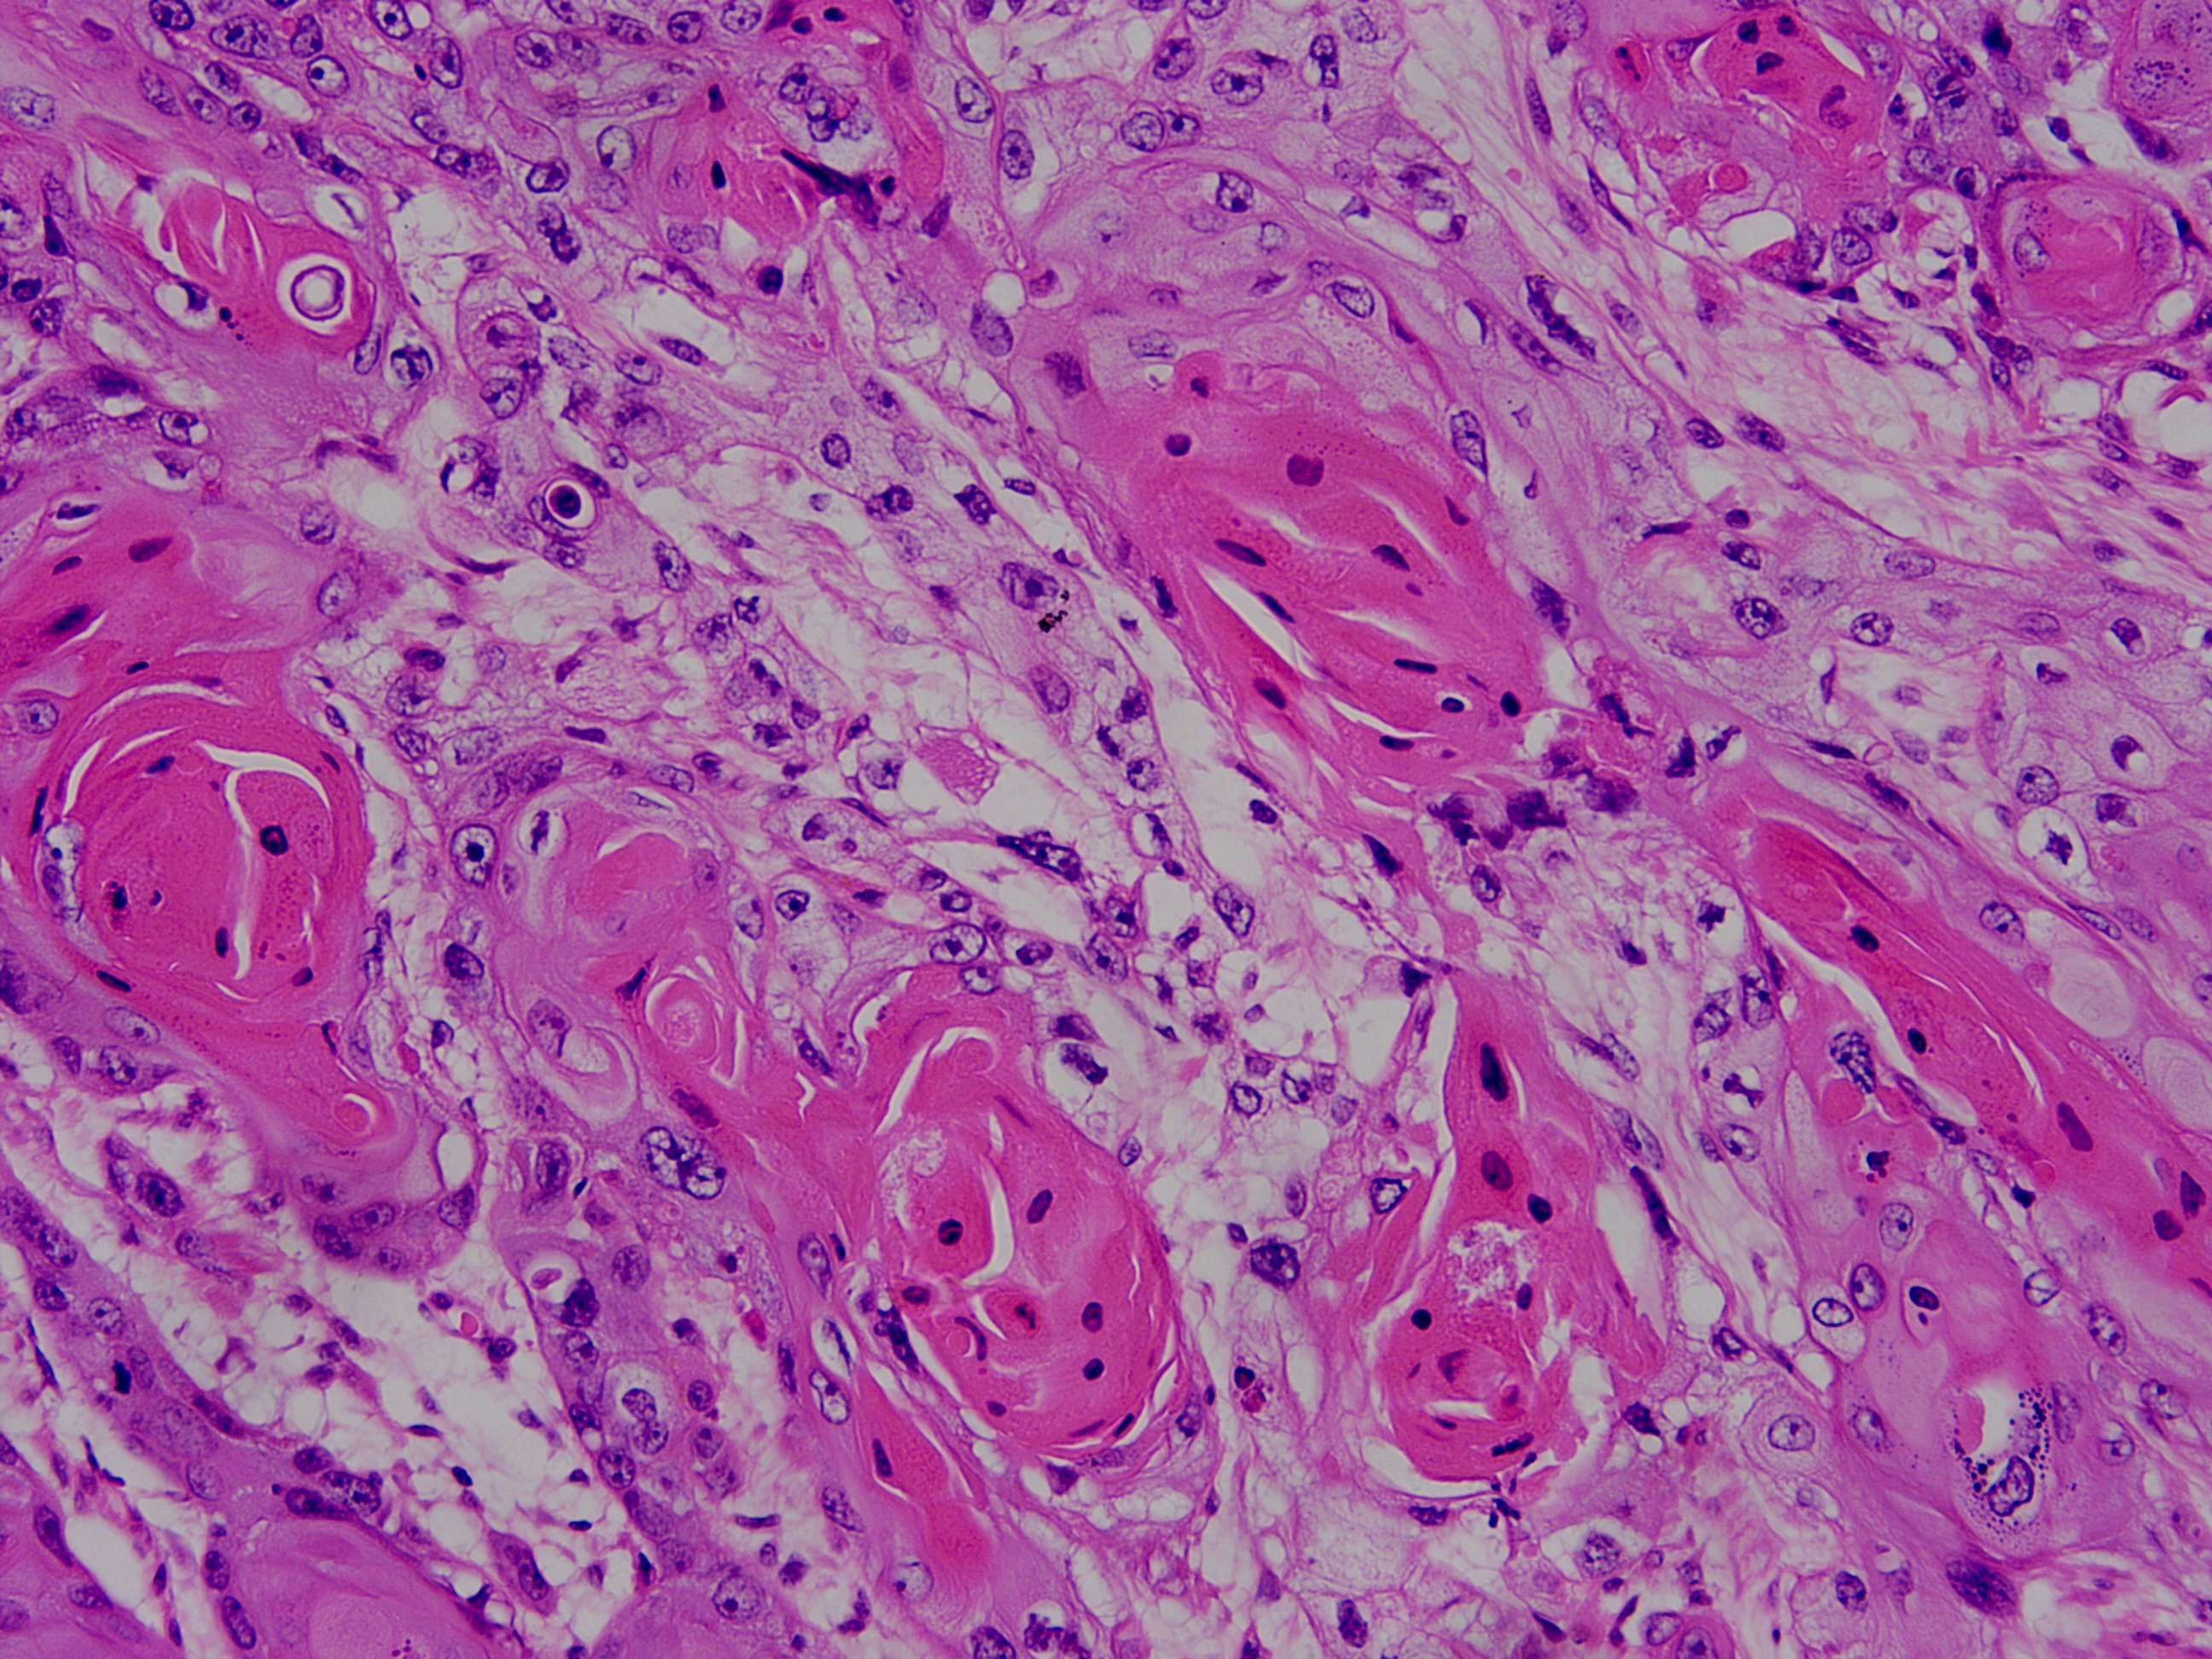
Image 1: H&E stain, 20× objective.
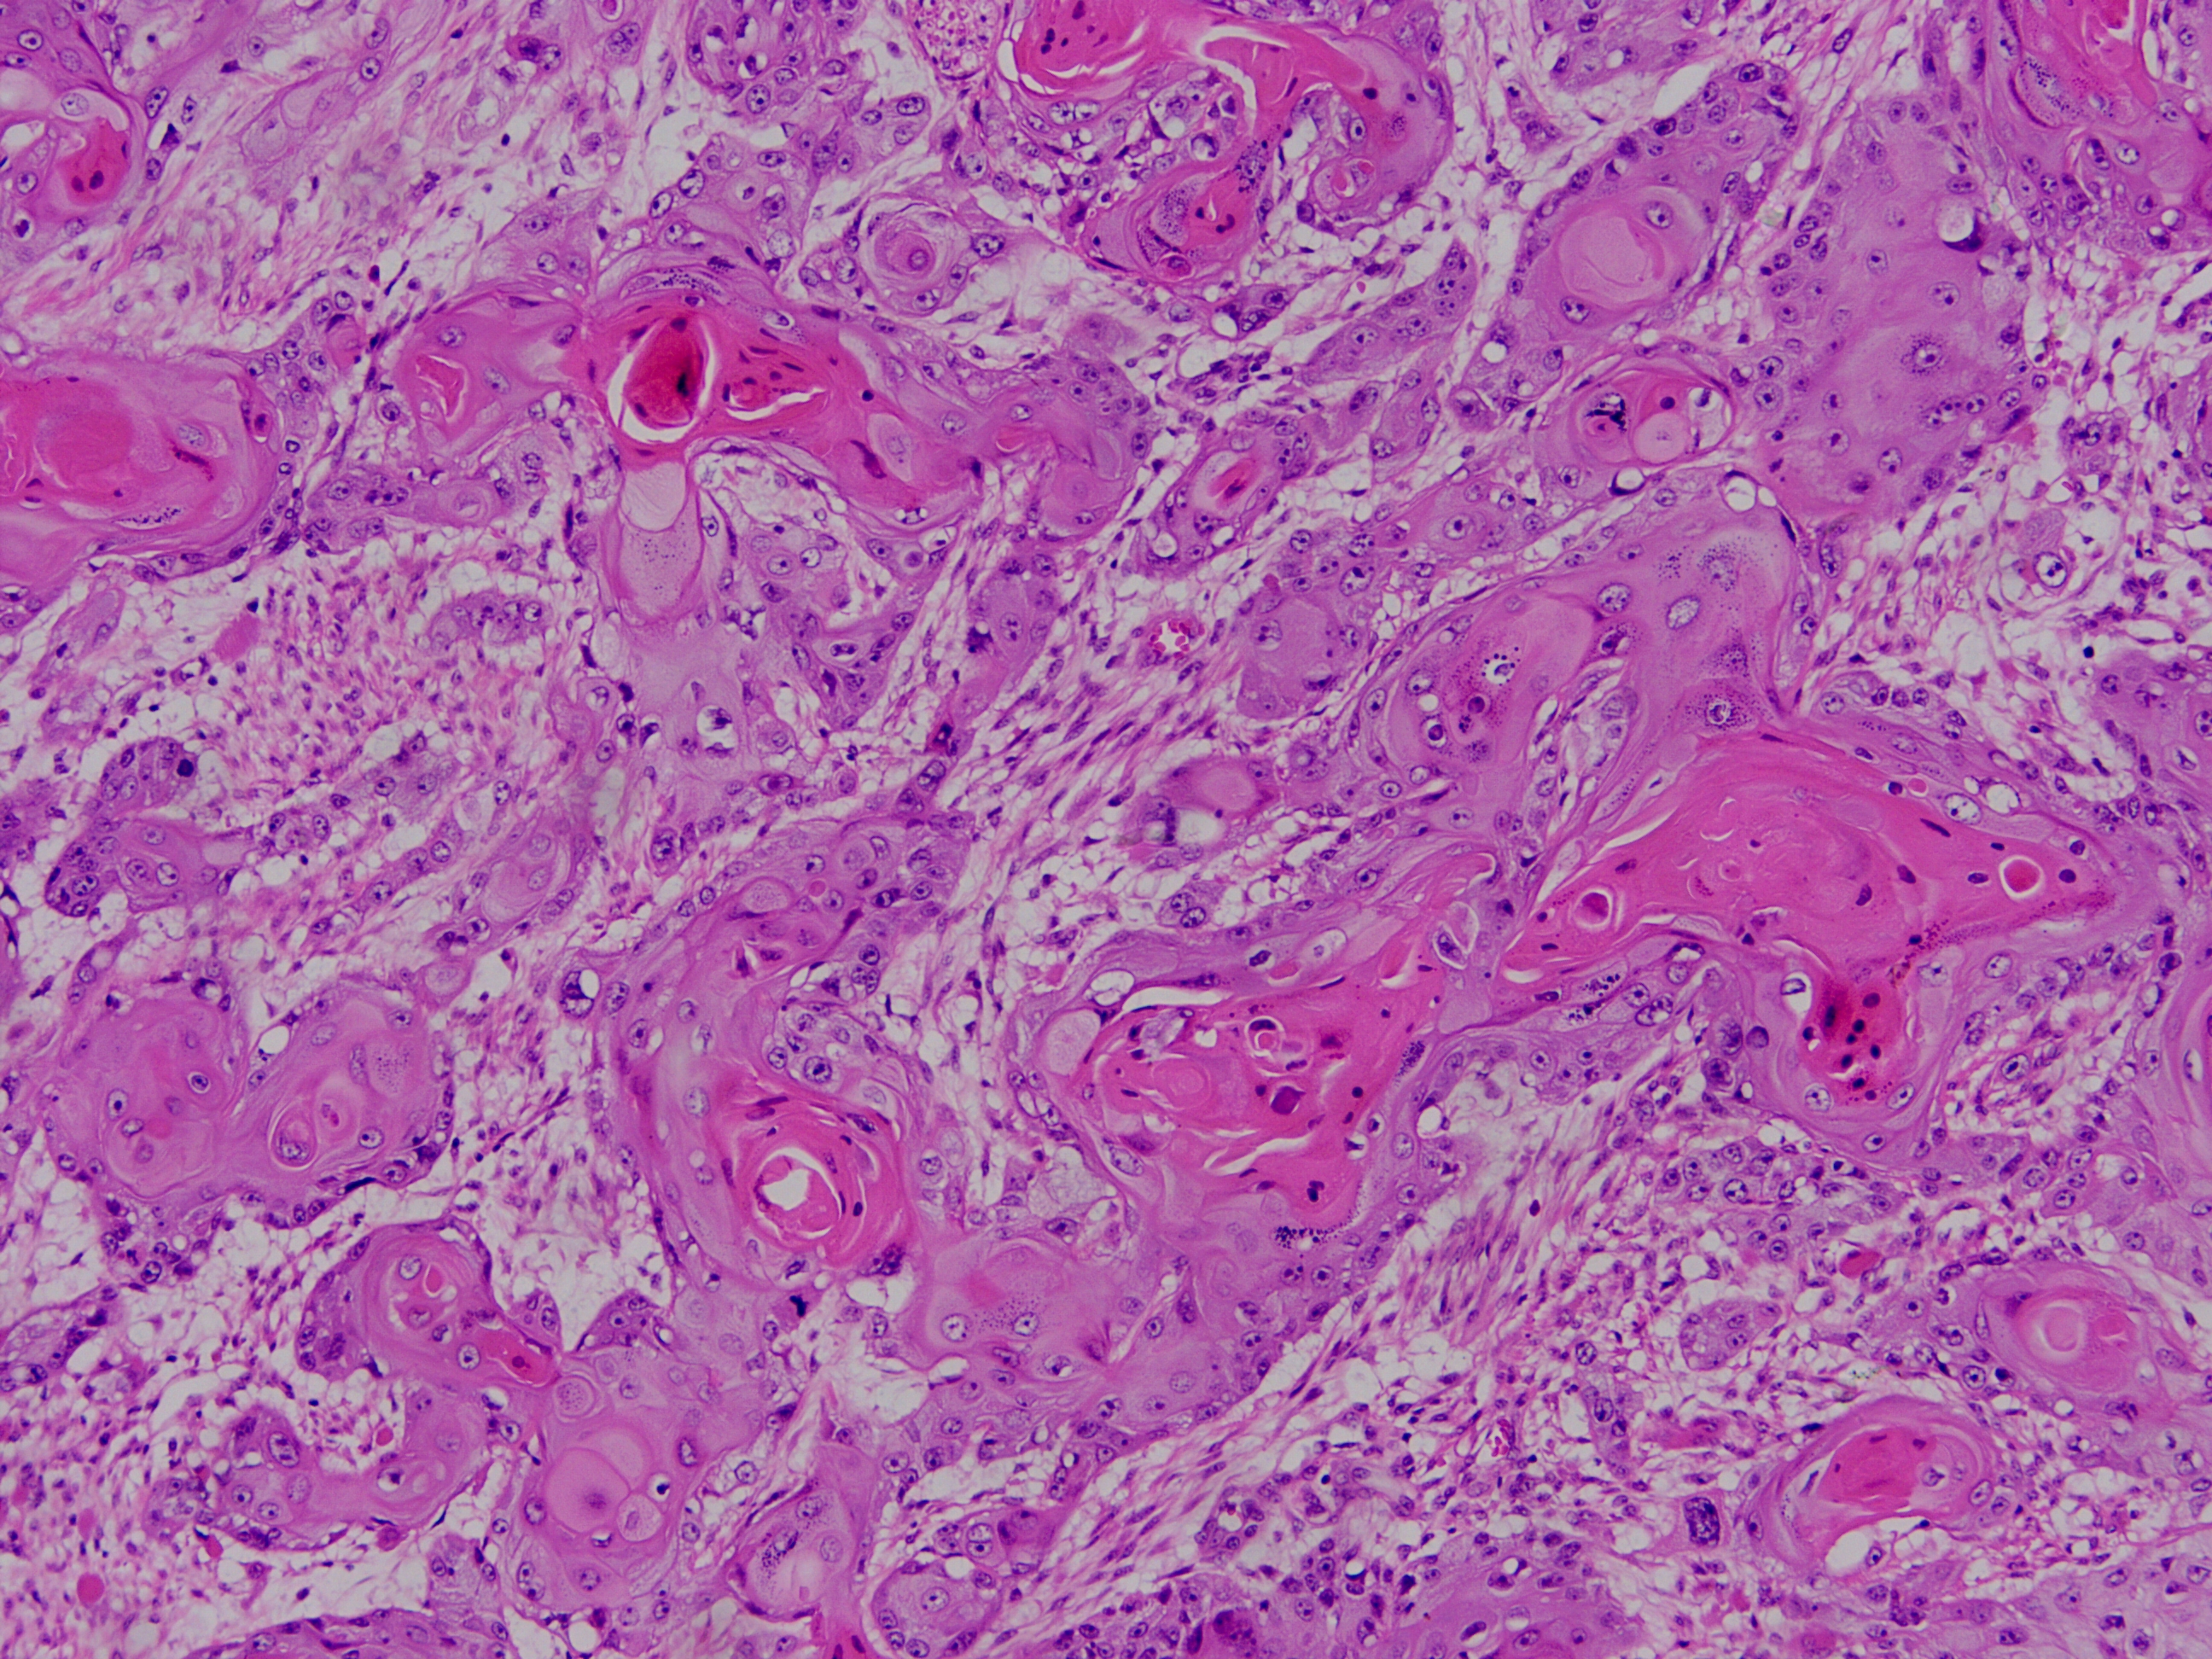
Image 2: H&E stain, 10× objective.
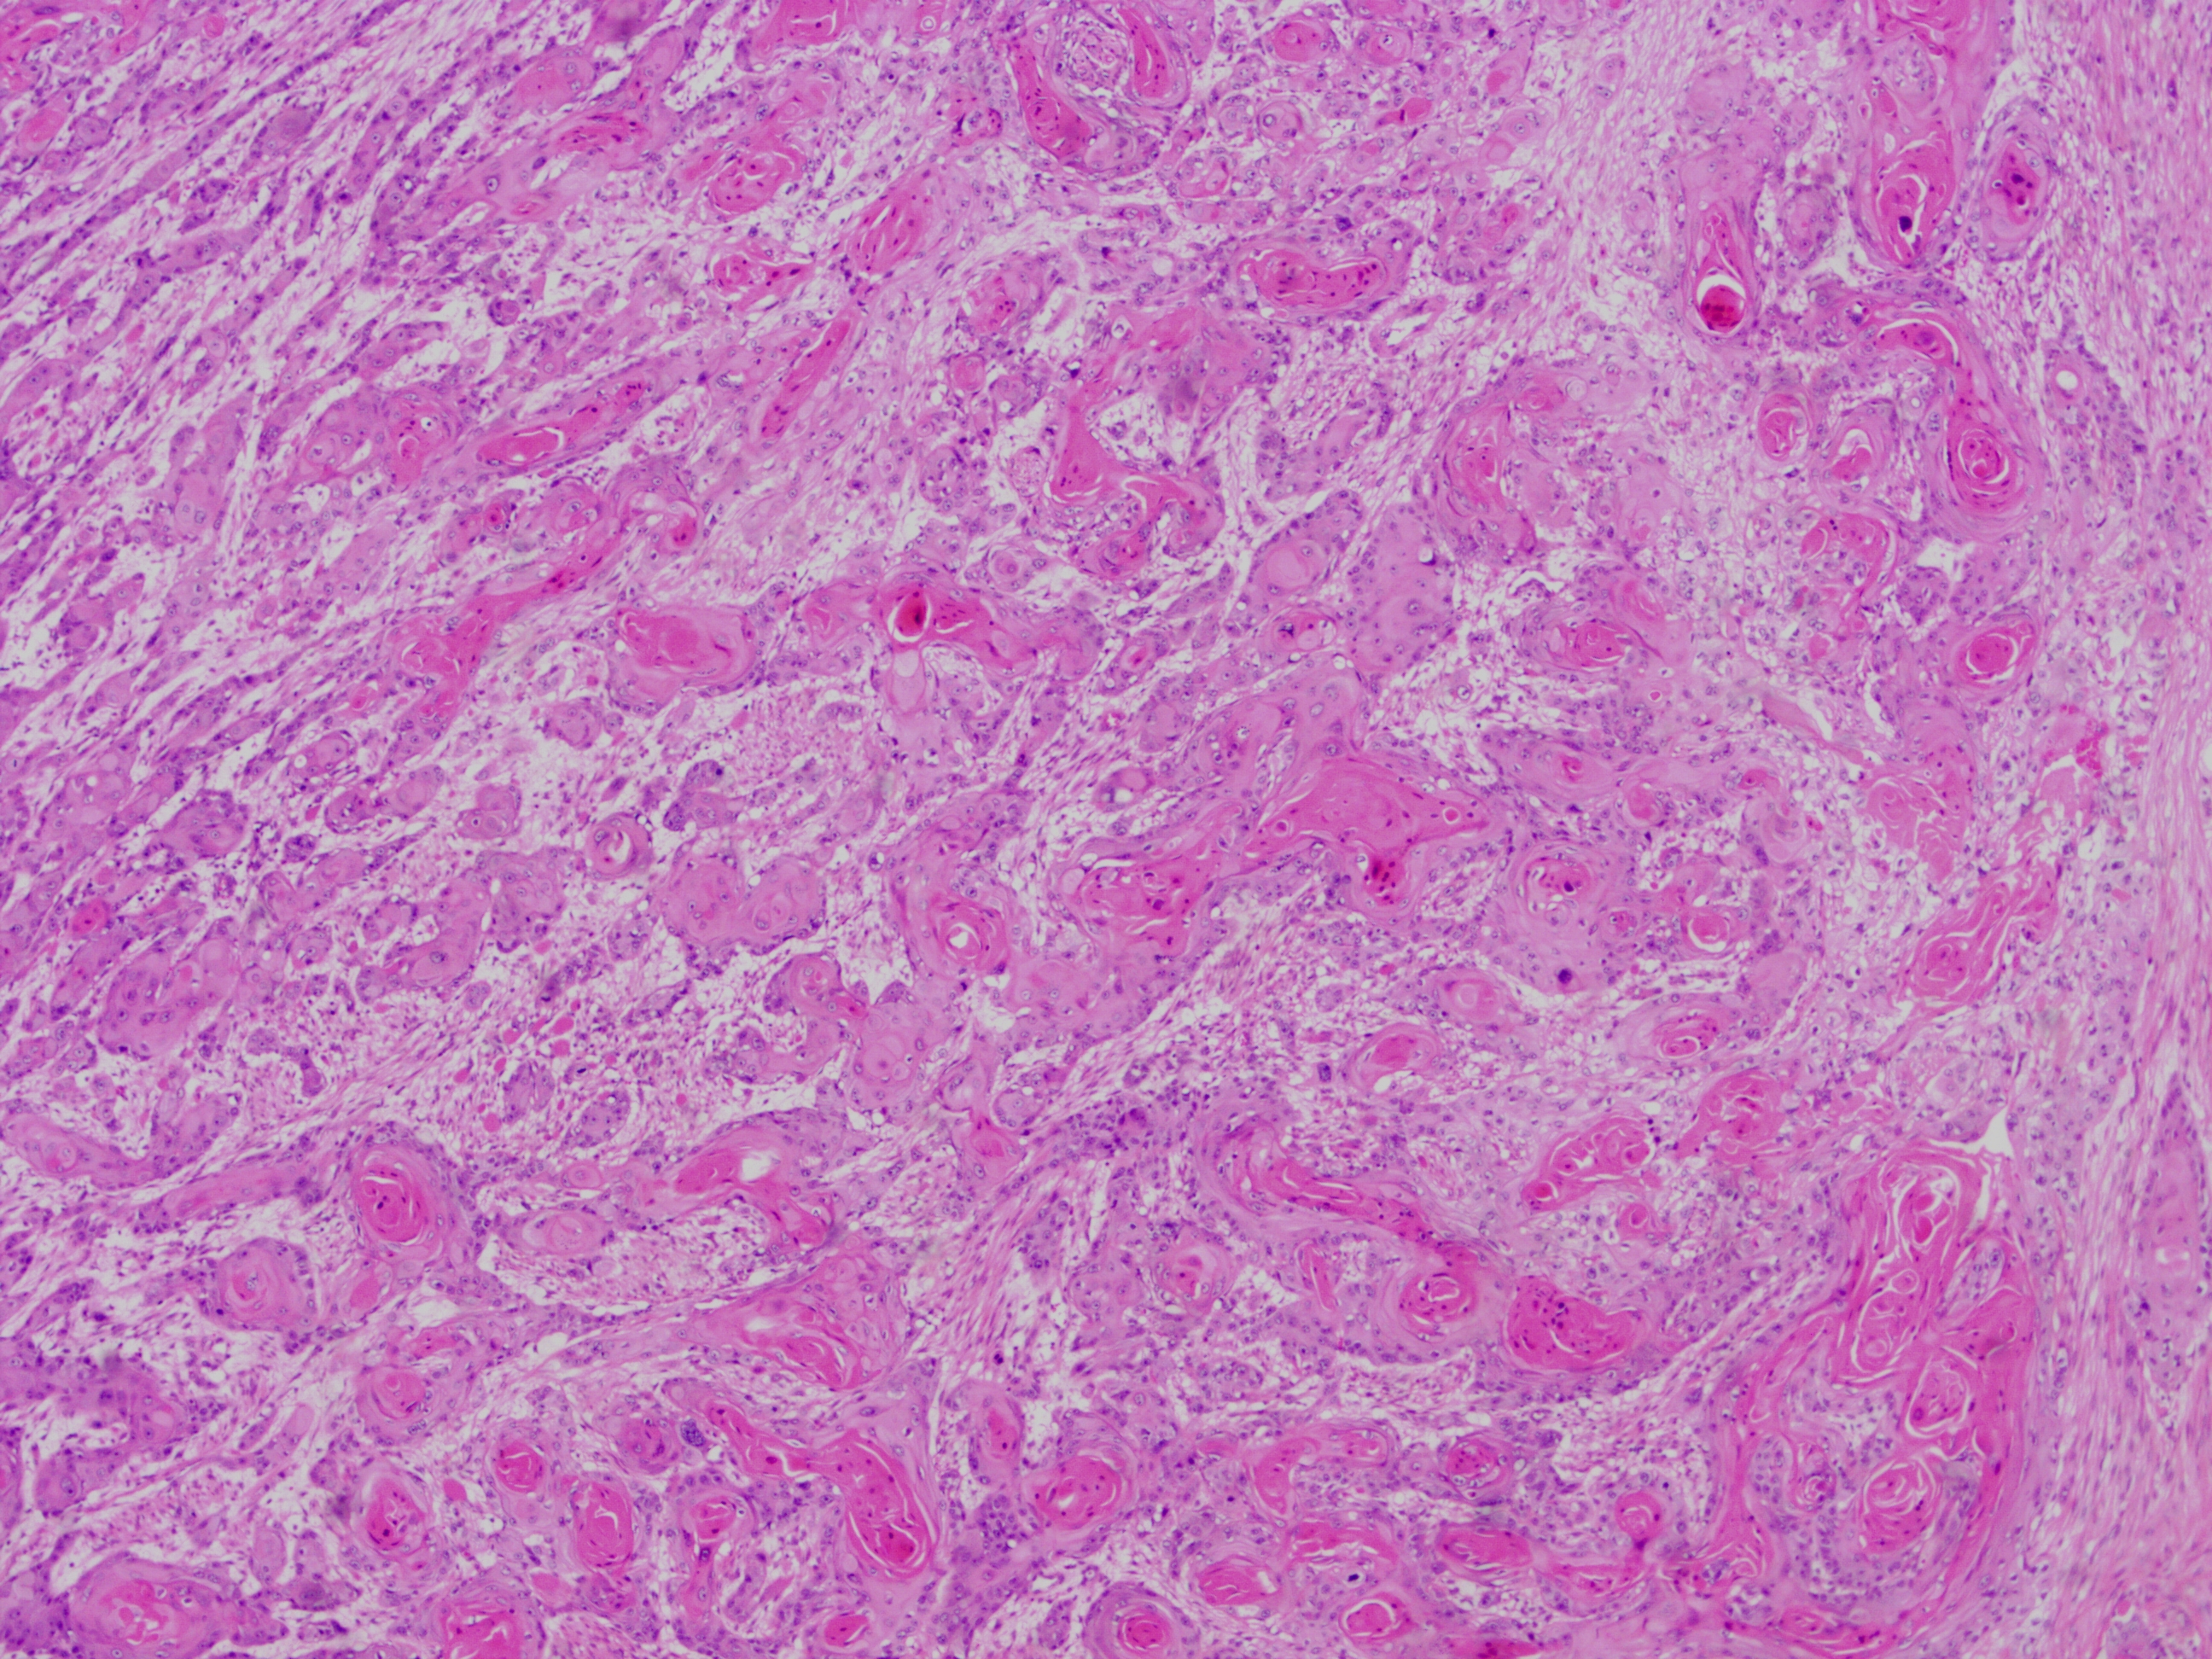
Image 3: H&E stain, 4× objective.
H&E section from the tongue showing the core of the tumor.
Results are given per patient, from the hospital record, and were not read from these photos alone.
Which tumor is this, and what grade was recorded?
Moderately differentiated oral squamous cell carcinoma.
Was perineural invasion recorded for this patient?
Yes, this was recorded.
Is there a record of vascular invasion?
No.
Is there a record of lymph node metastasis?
No.
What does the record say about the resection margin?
Negative.